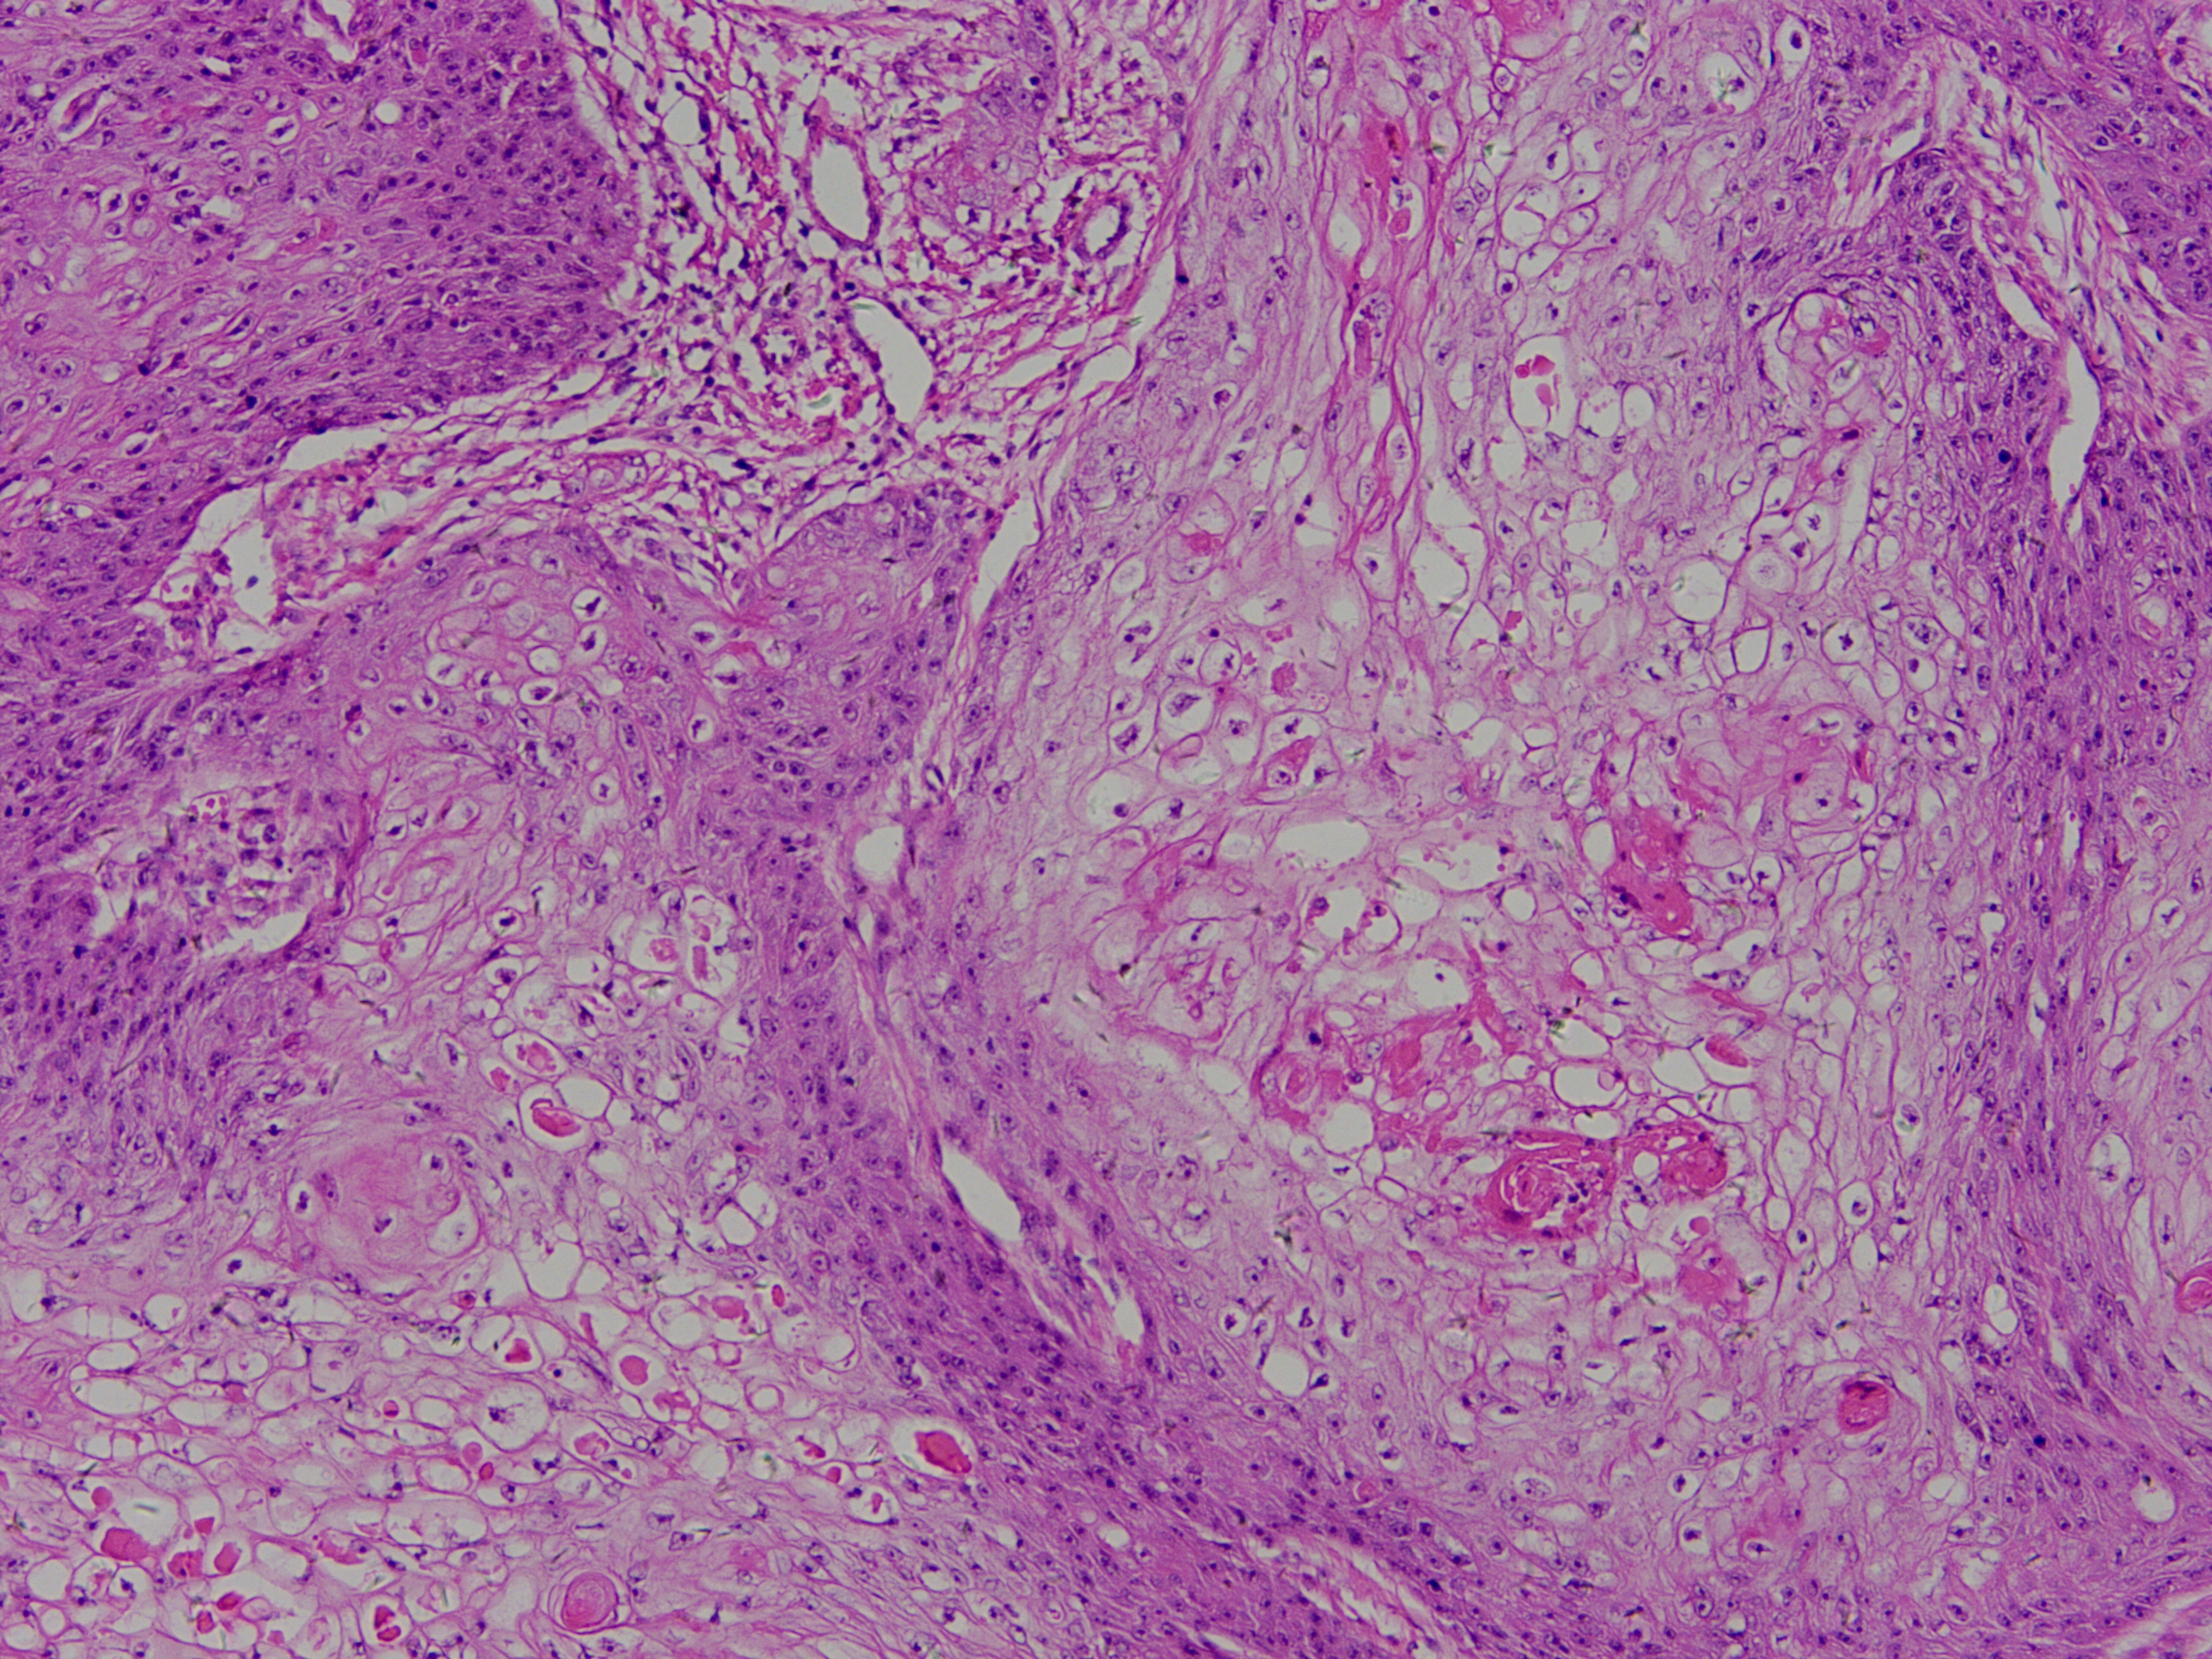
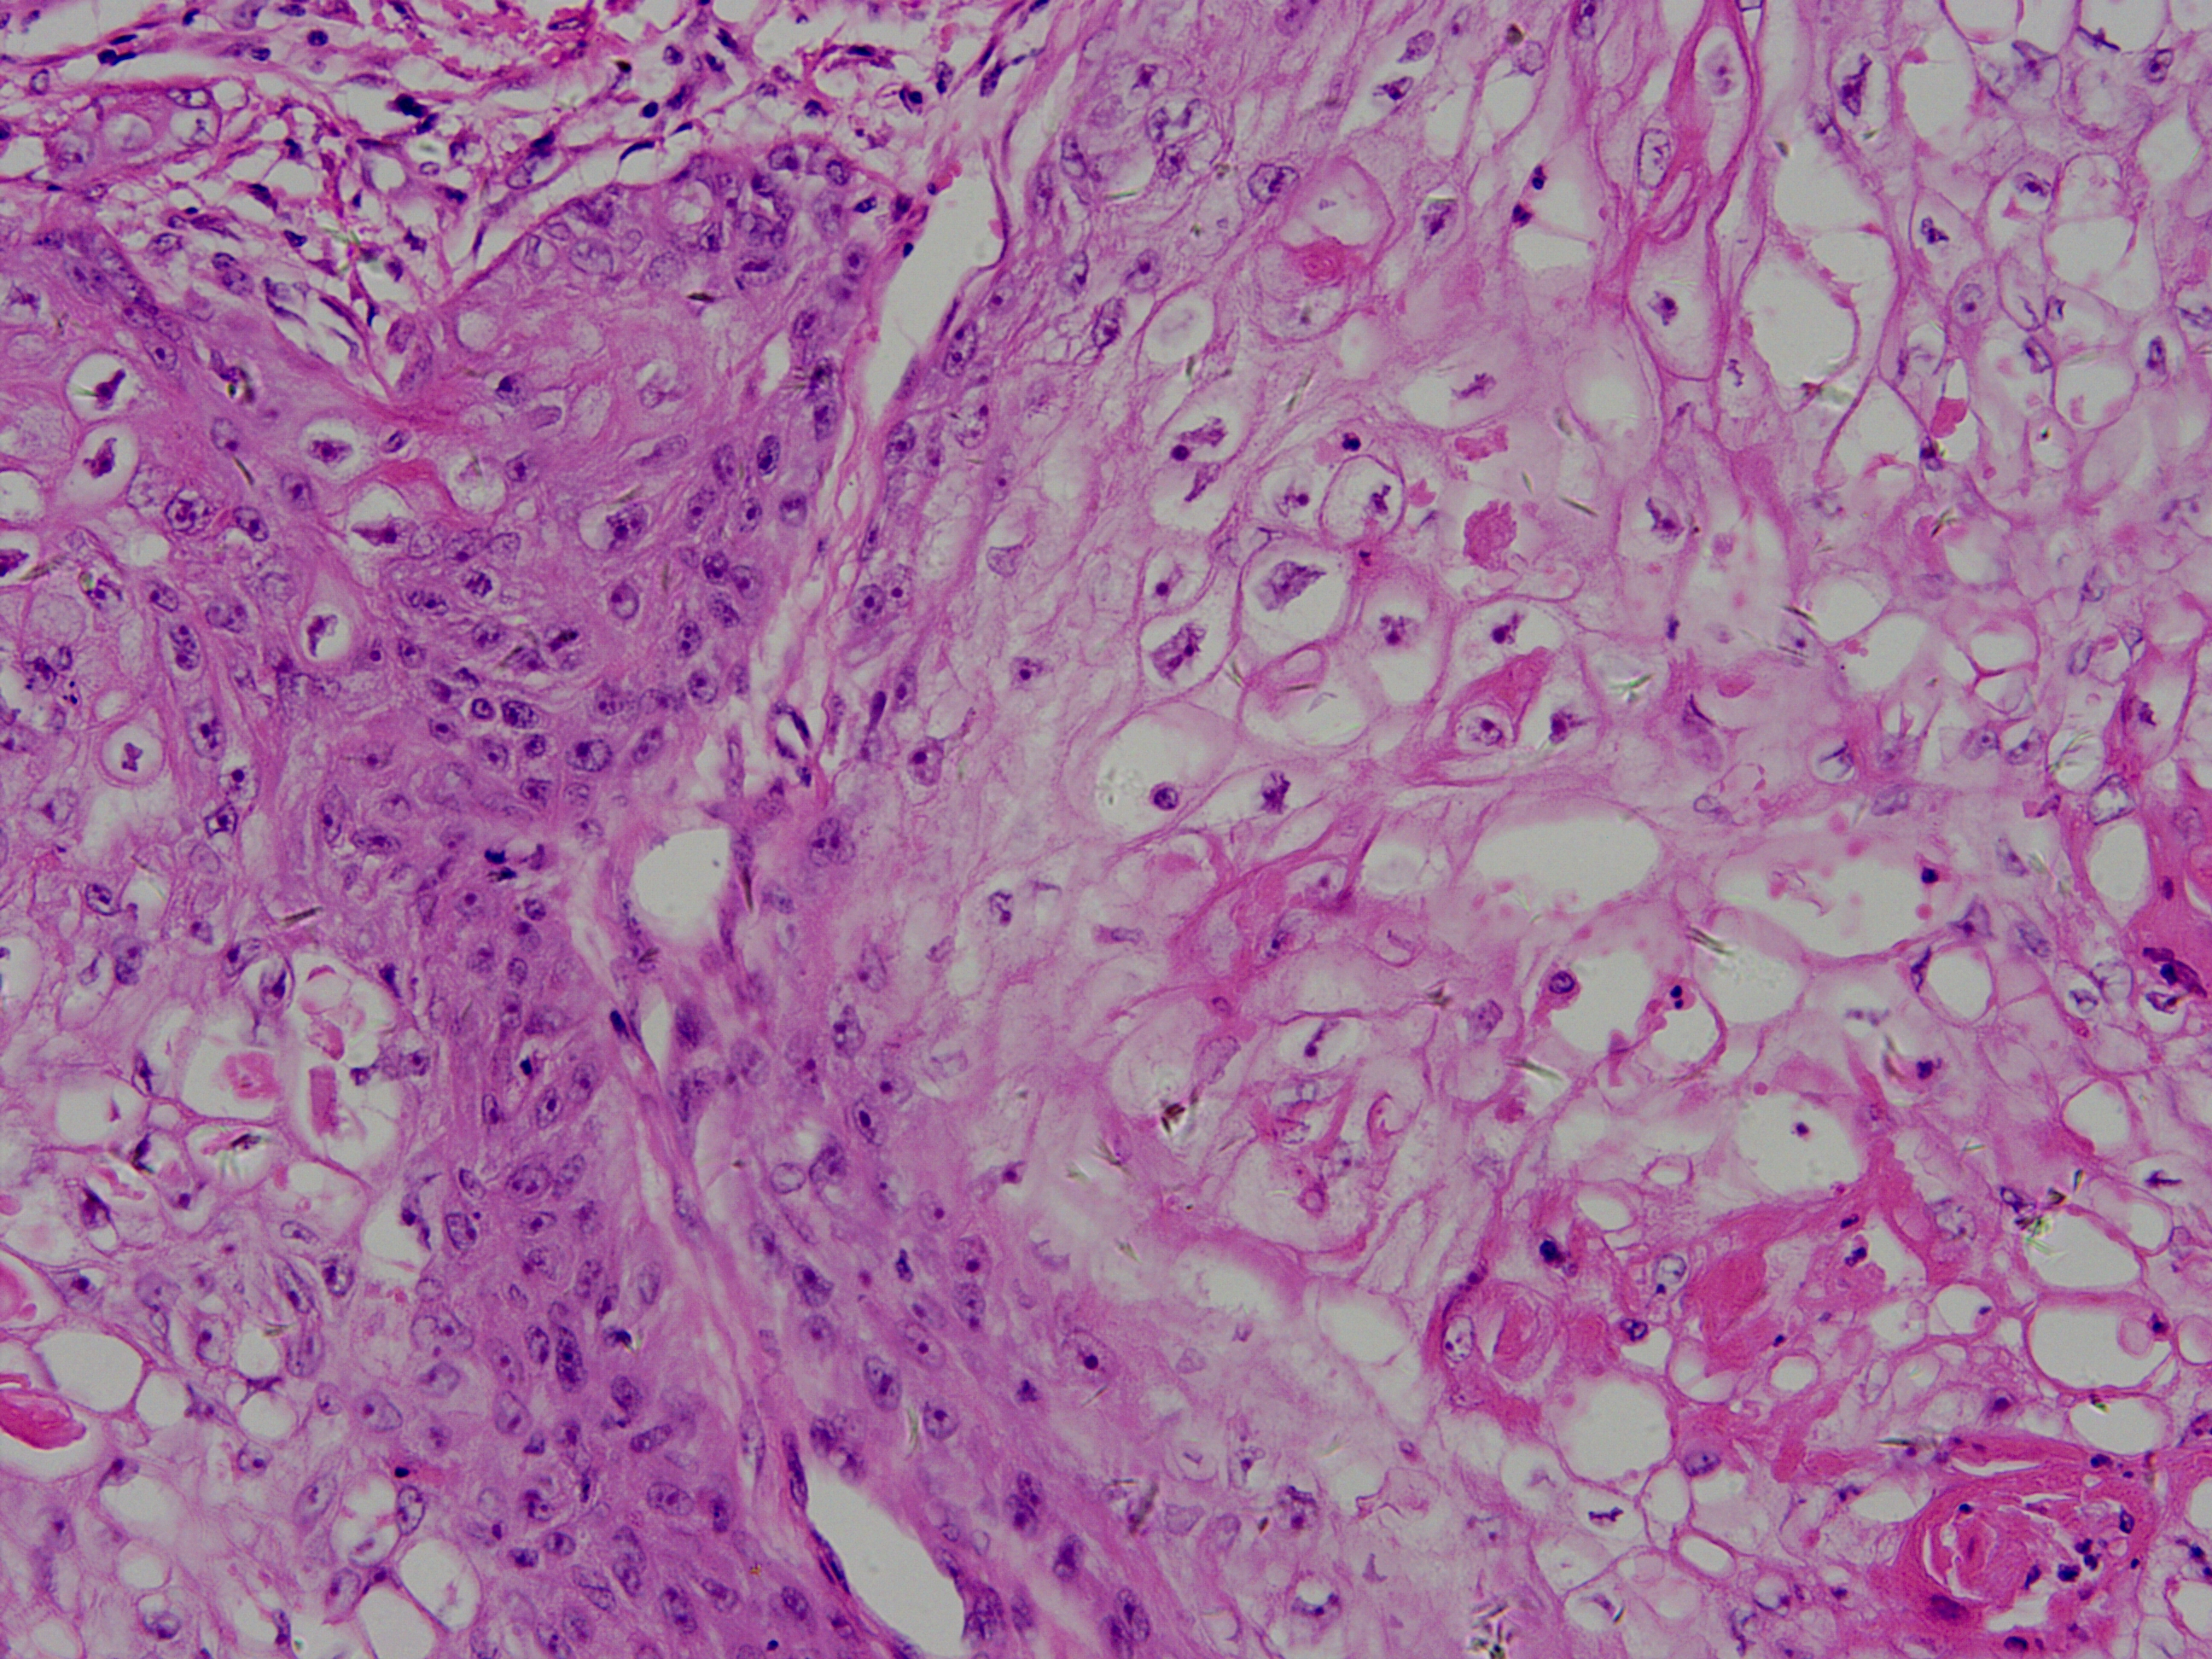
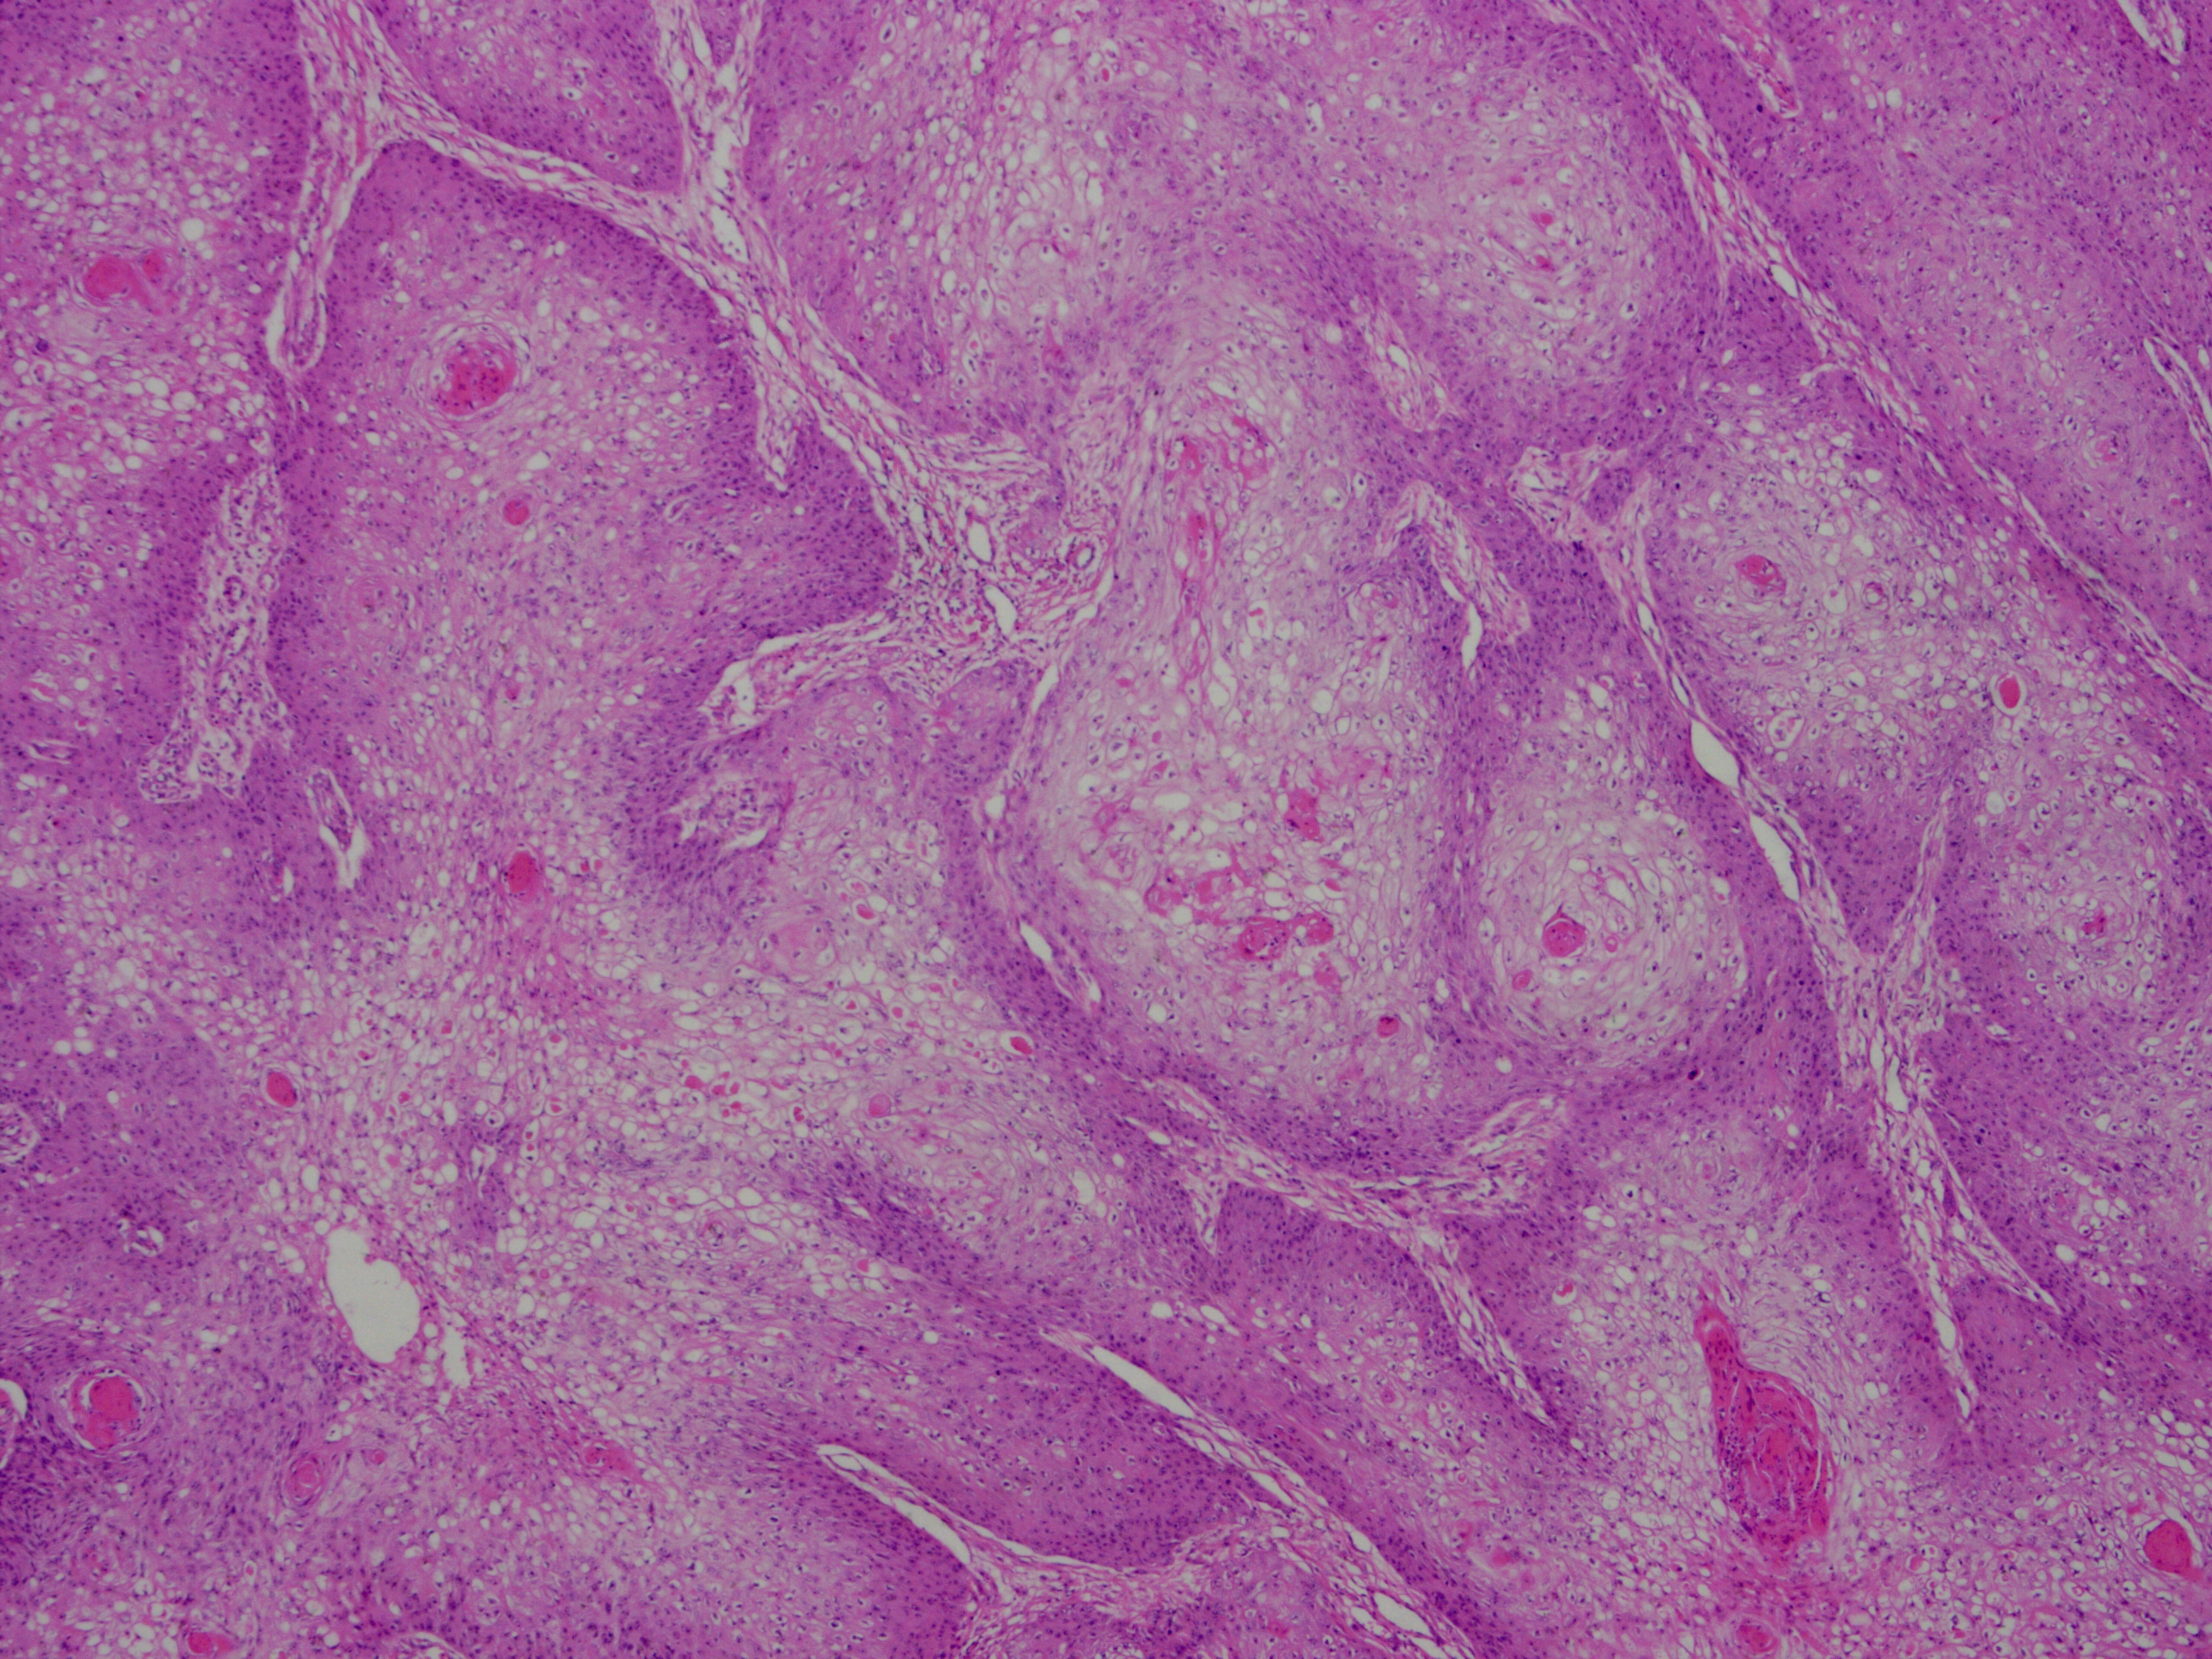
Light microscopy, hematoxylin and eosin stain, tissue from the buccal mucosa. In view is the core of the tumor using 10x, 20x and 4x objectives, in that order.
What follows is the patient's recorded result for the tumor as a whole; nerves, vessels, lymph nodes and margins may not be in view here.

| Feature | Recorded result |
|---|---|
| Diagnosis | oral squamous cell carcinoma |
| Tumor differentiation | well differentiated |
| Vascular invasion | not recorded |
| Perineural invasion (PNI) | not recorded |
| Regional lymph node metastasis | not recorded |
| Resection margin | negative |